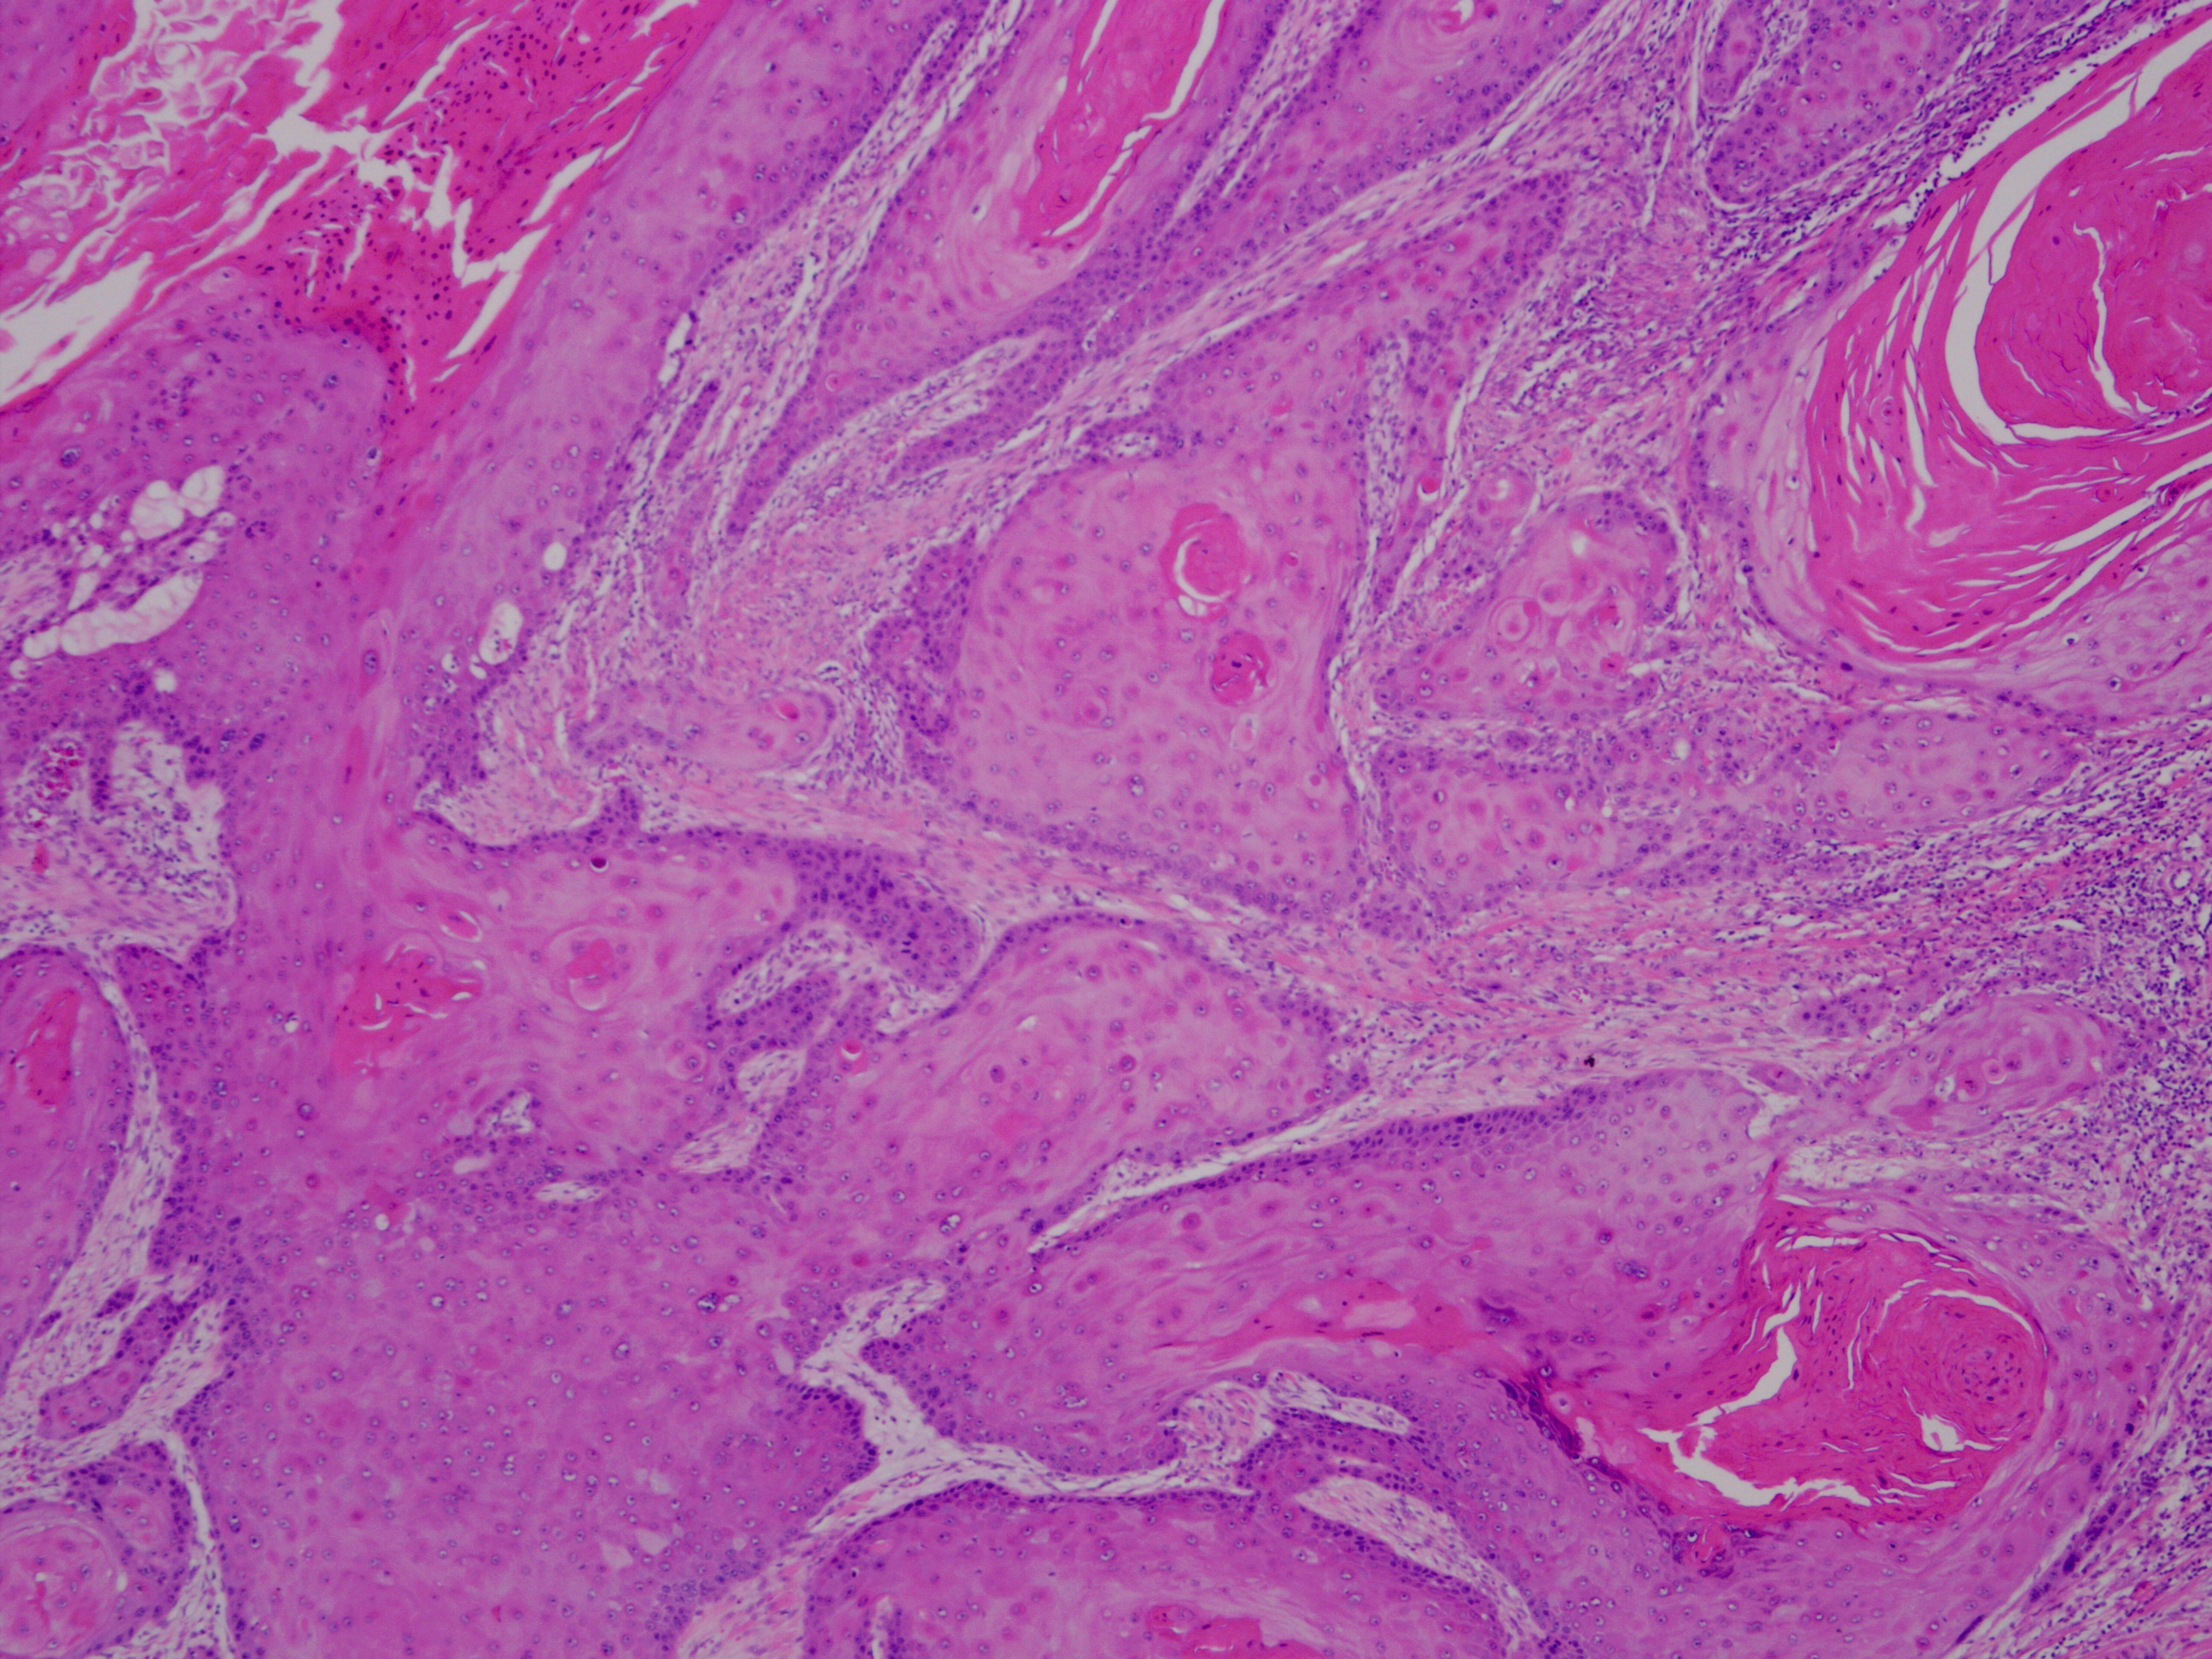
Above: original magnification x40.
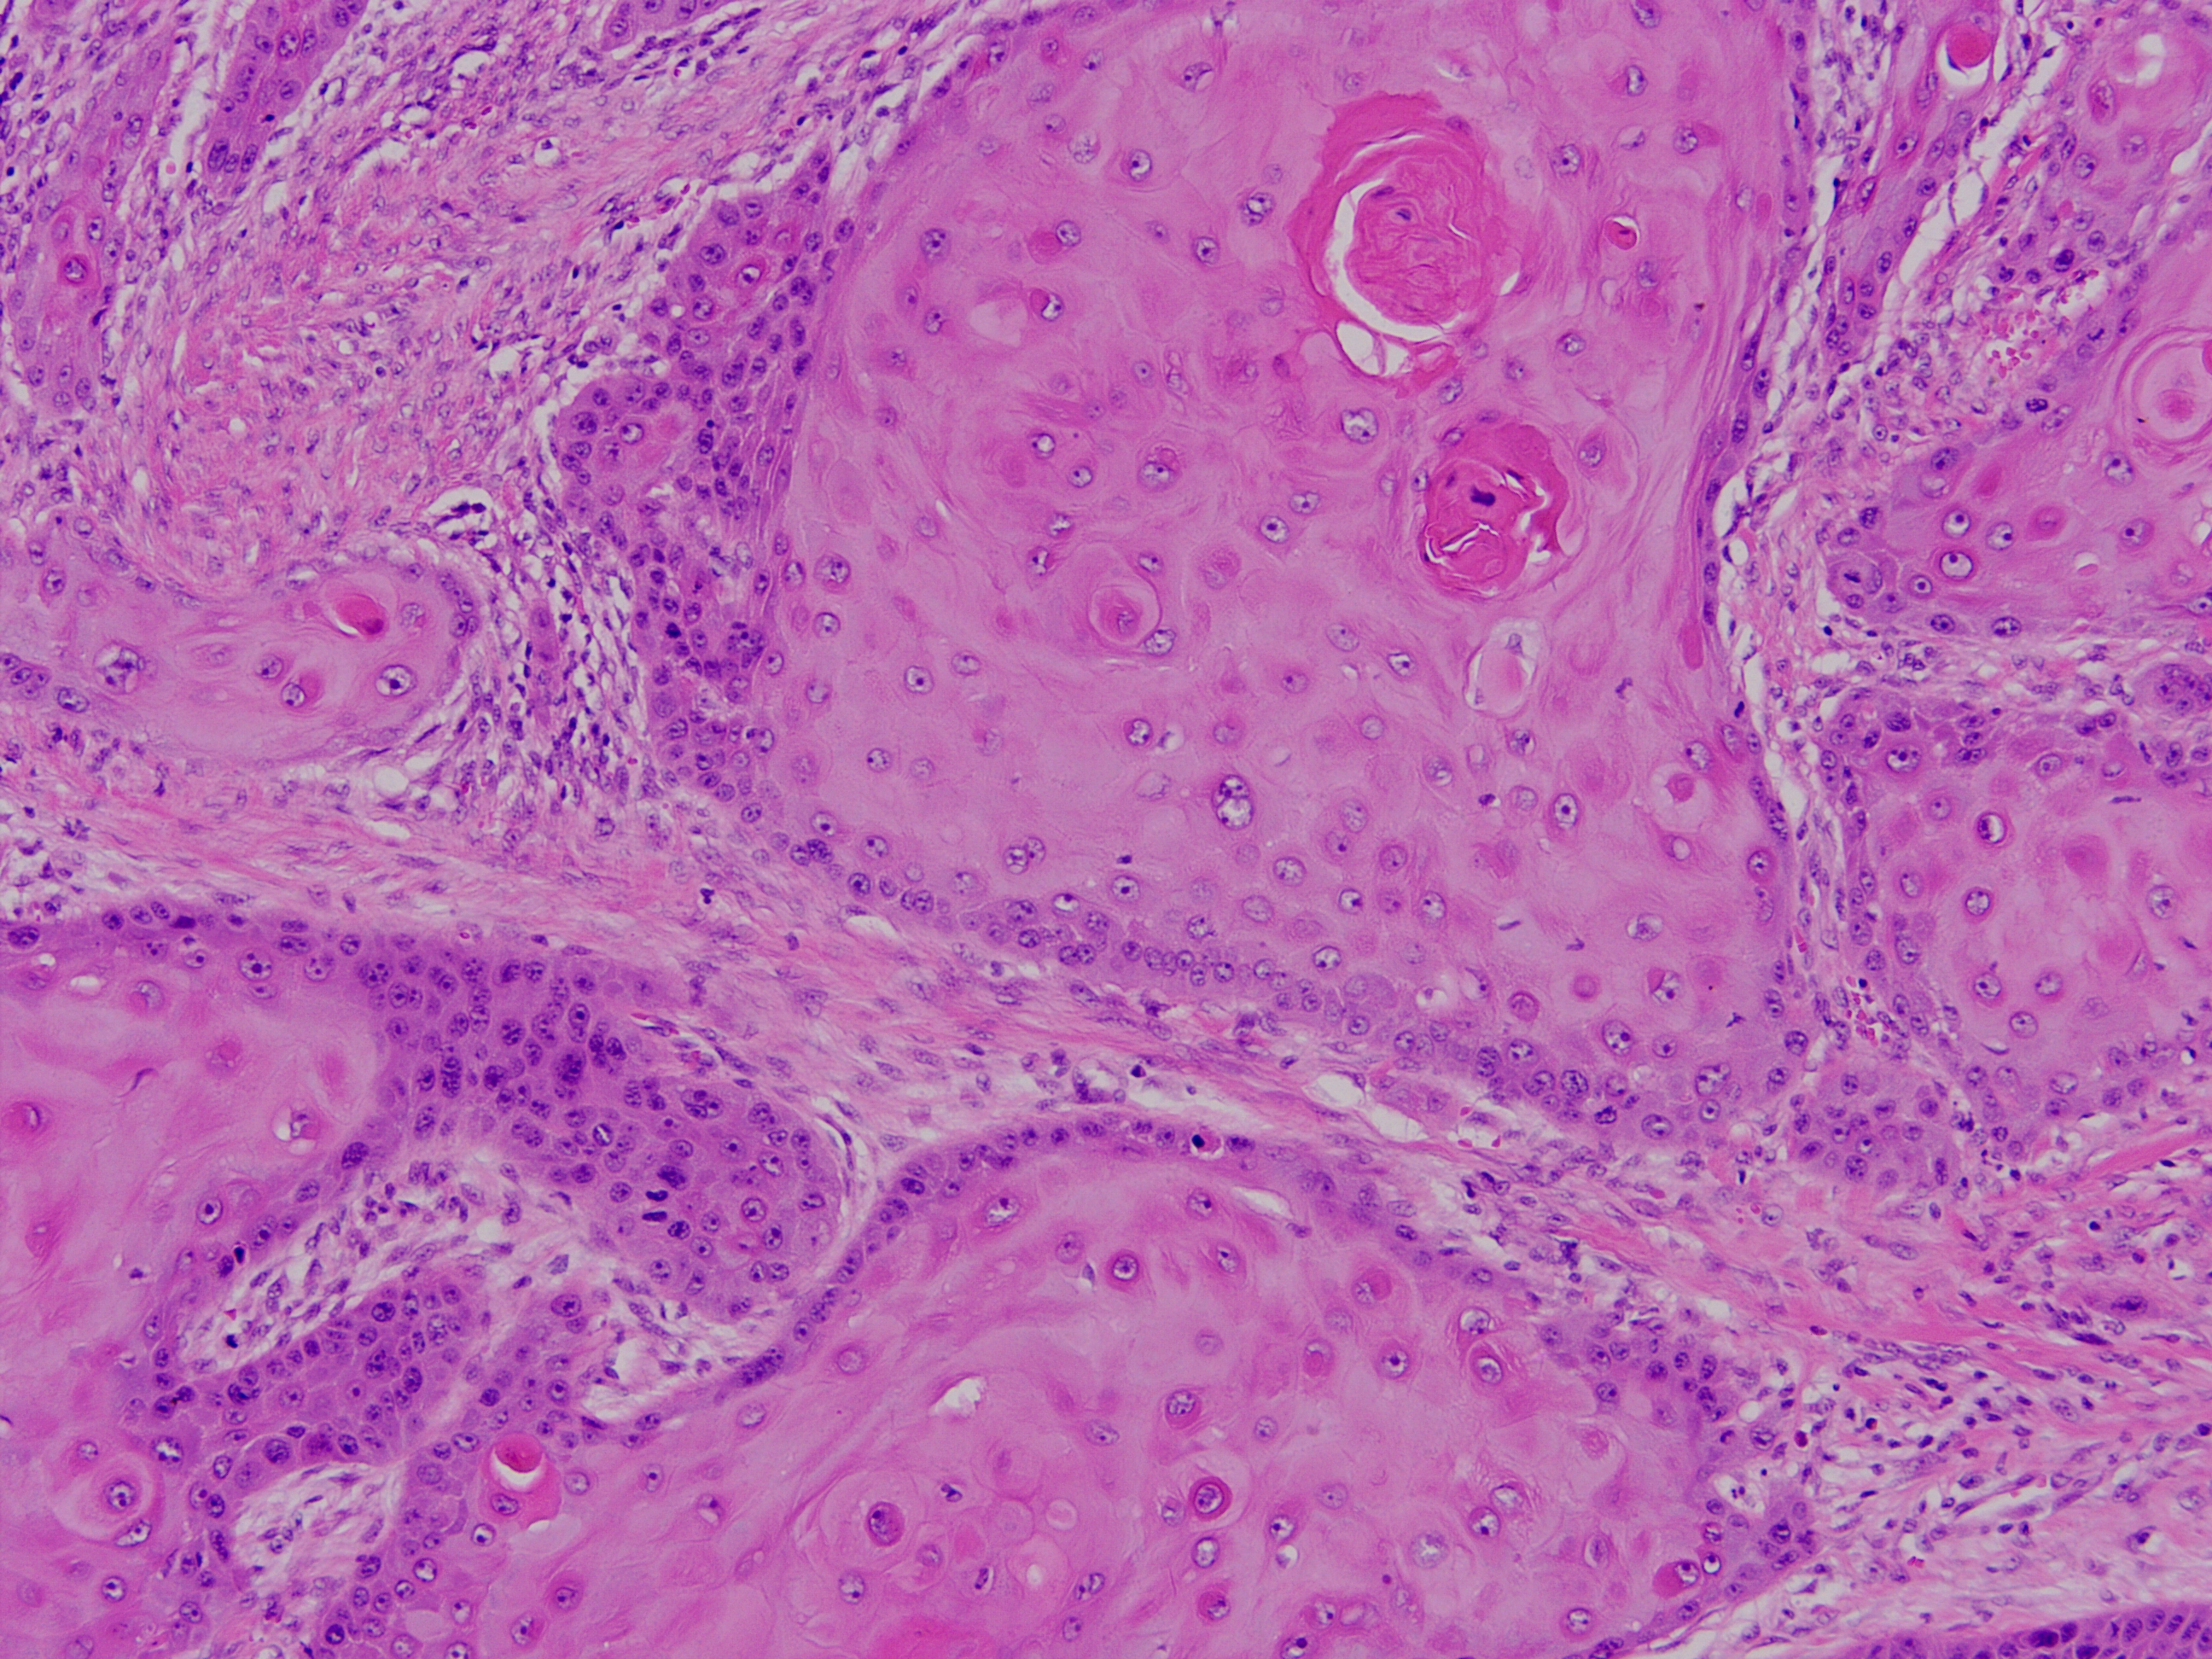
Above: original magnification x100.
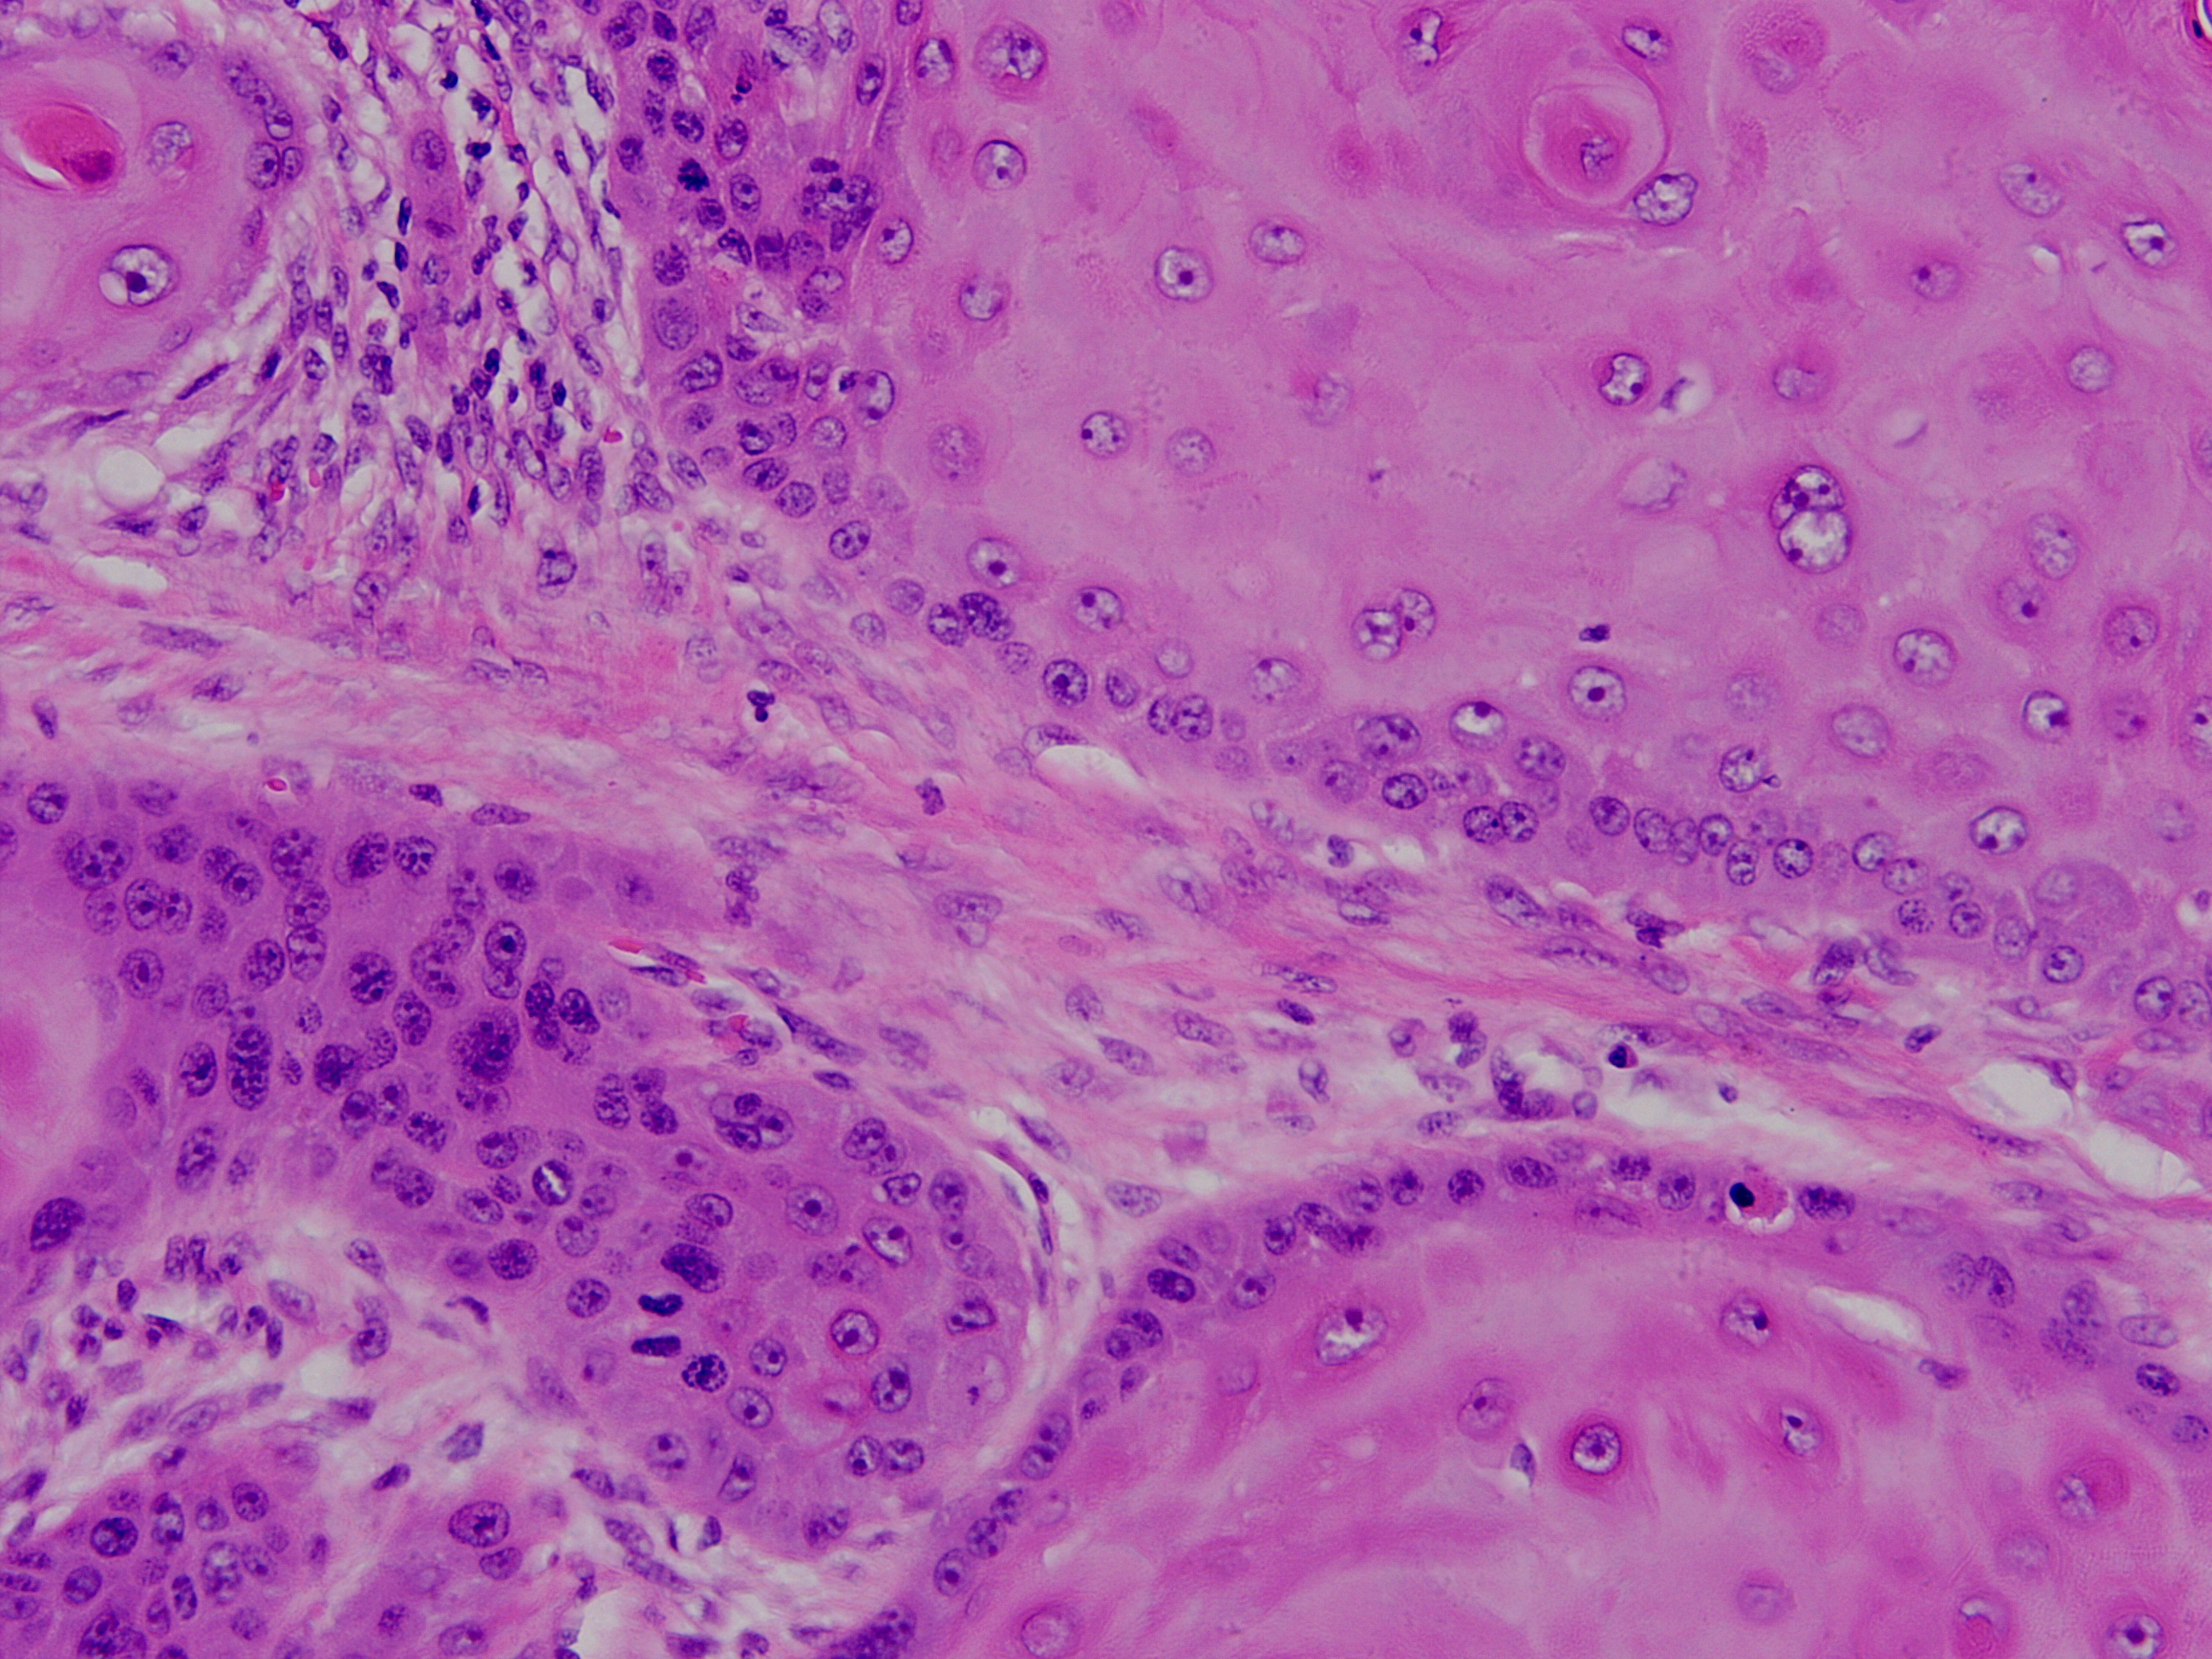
Above: original magnification x200.
H&E-stained tissue from a patient who had surgery for a lesion of the tongue. The photos show the tumor.
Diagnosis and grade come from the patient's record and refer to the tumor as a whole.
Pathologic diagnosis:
Well differentiated squamous cell carcinoma of the tongue.